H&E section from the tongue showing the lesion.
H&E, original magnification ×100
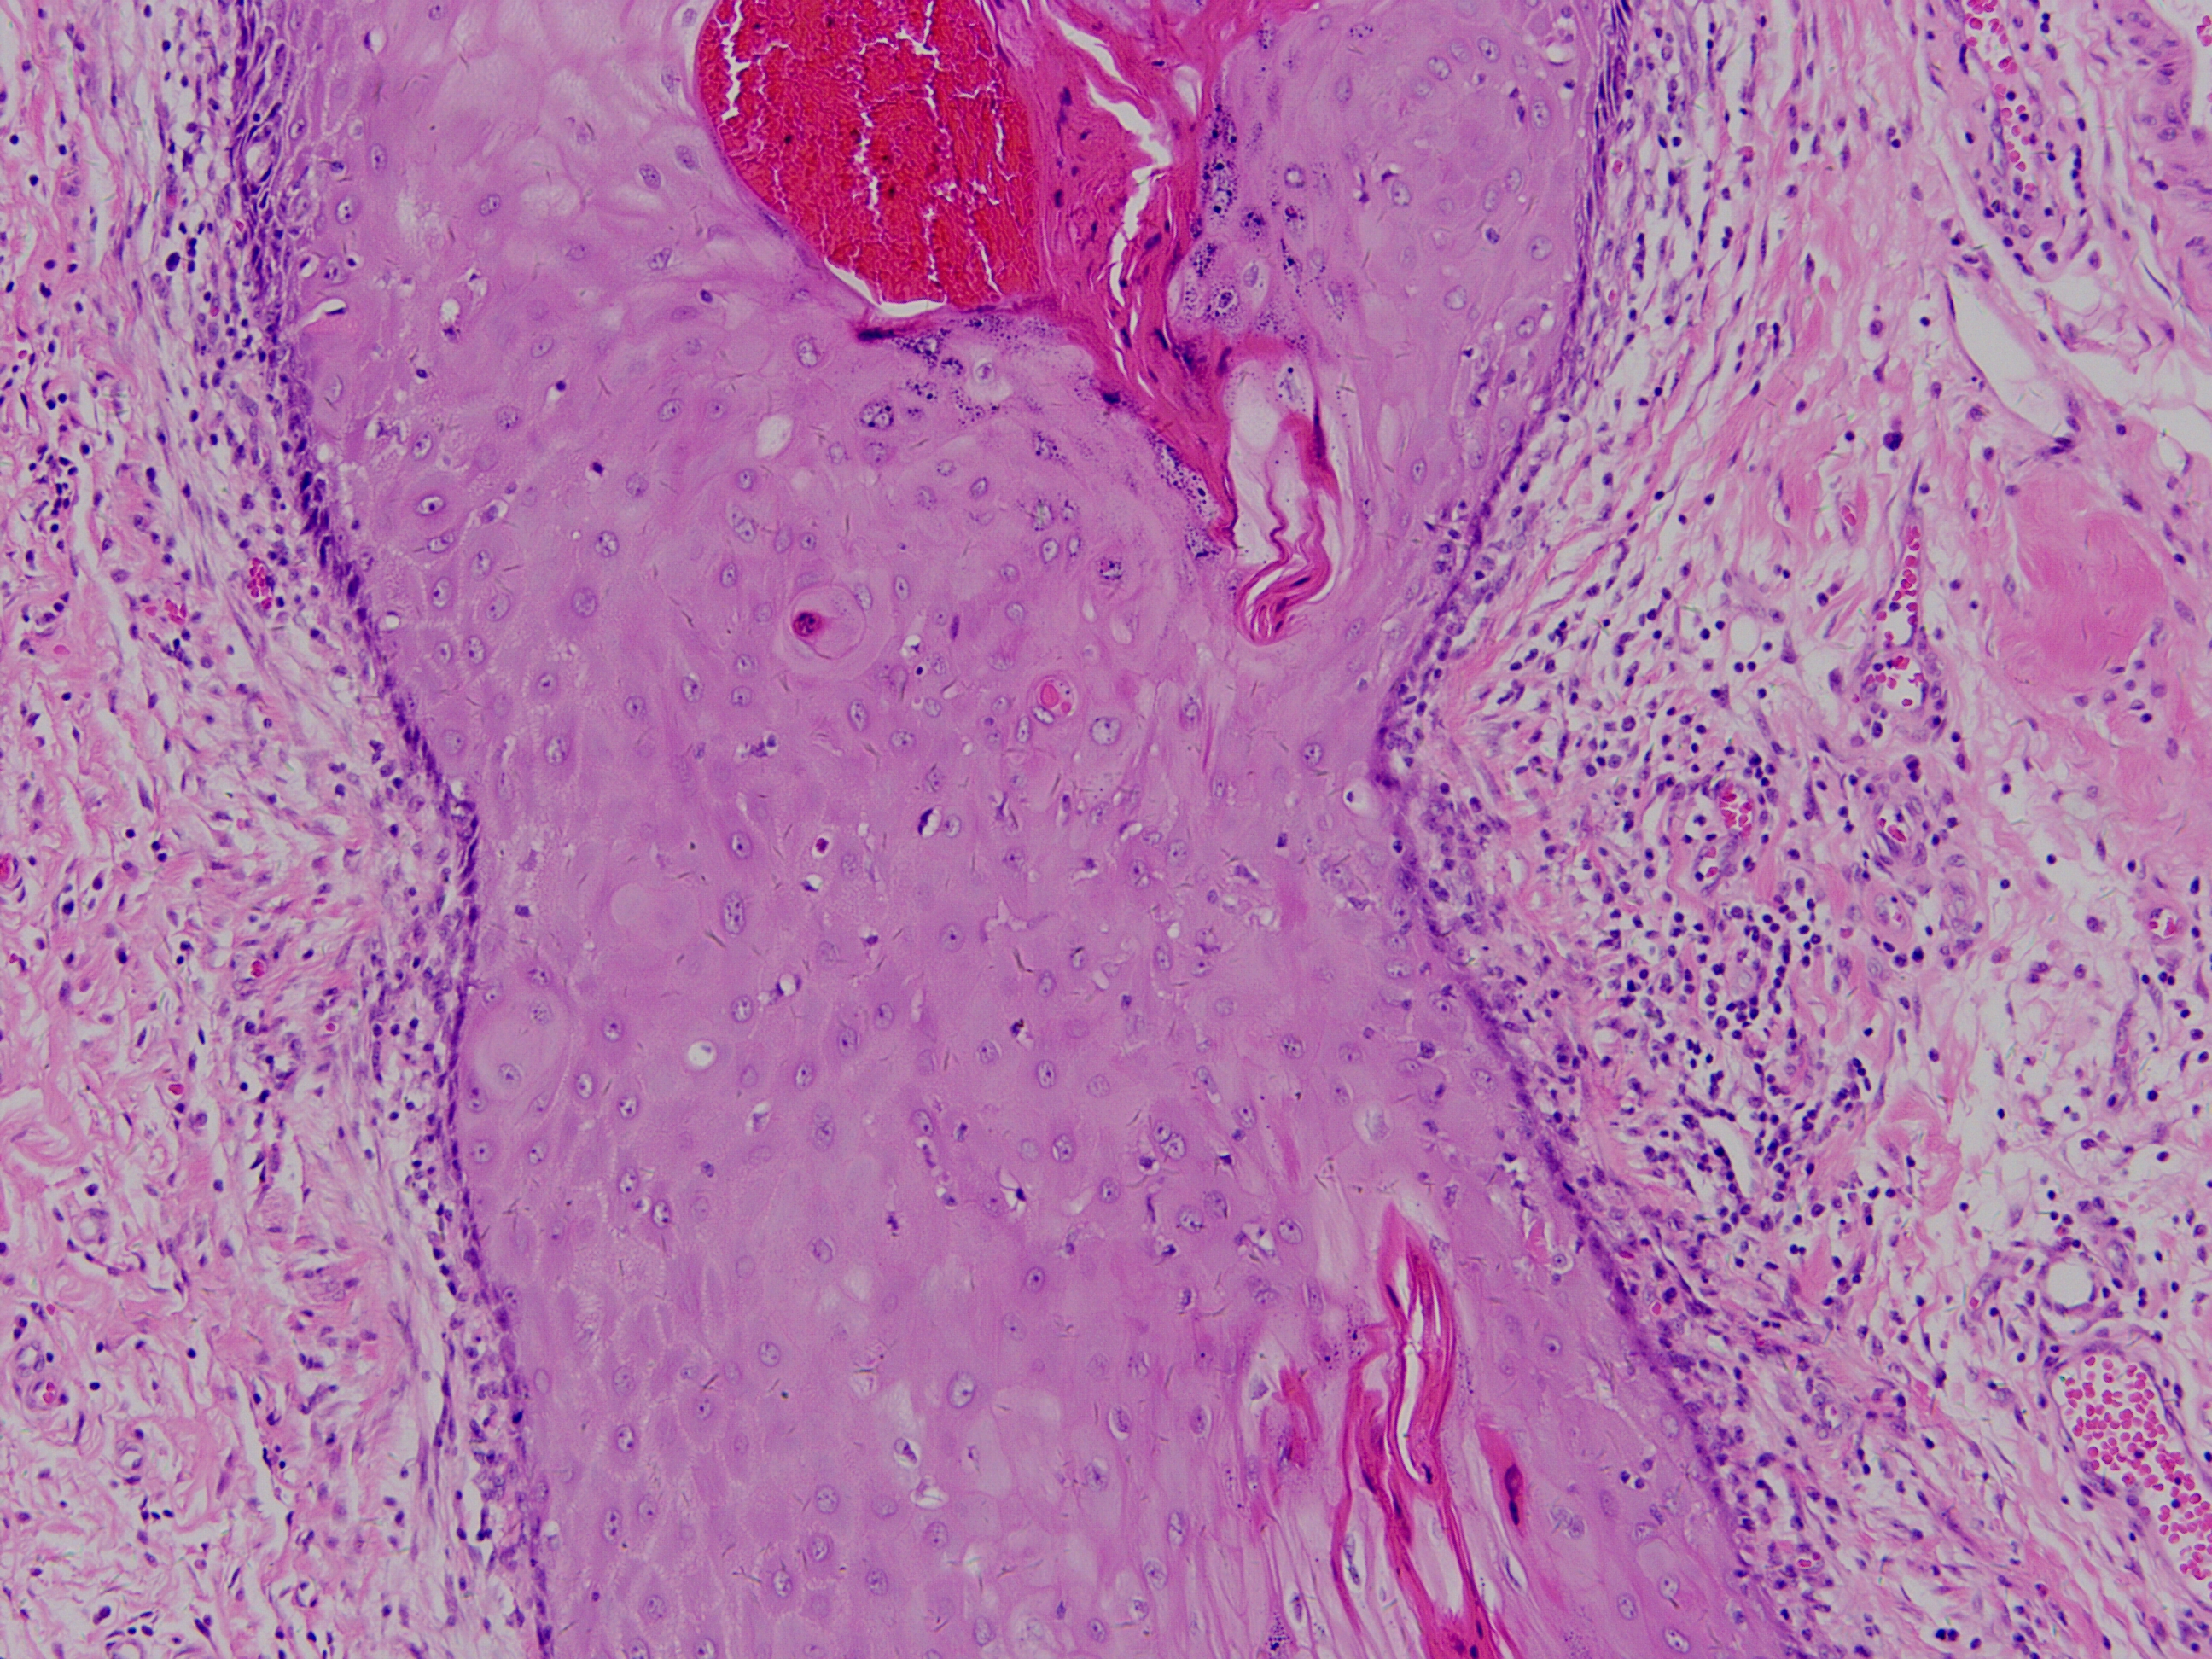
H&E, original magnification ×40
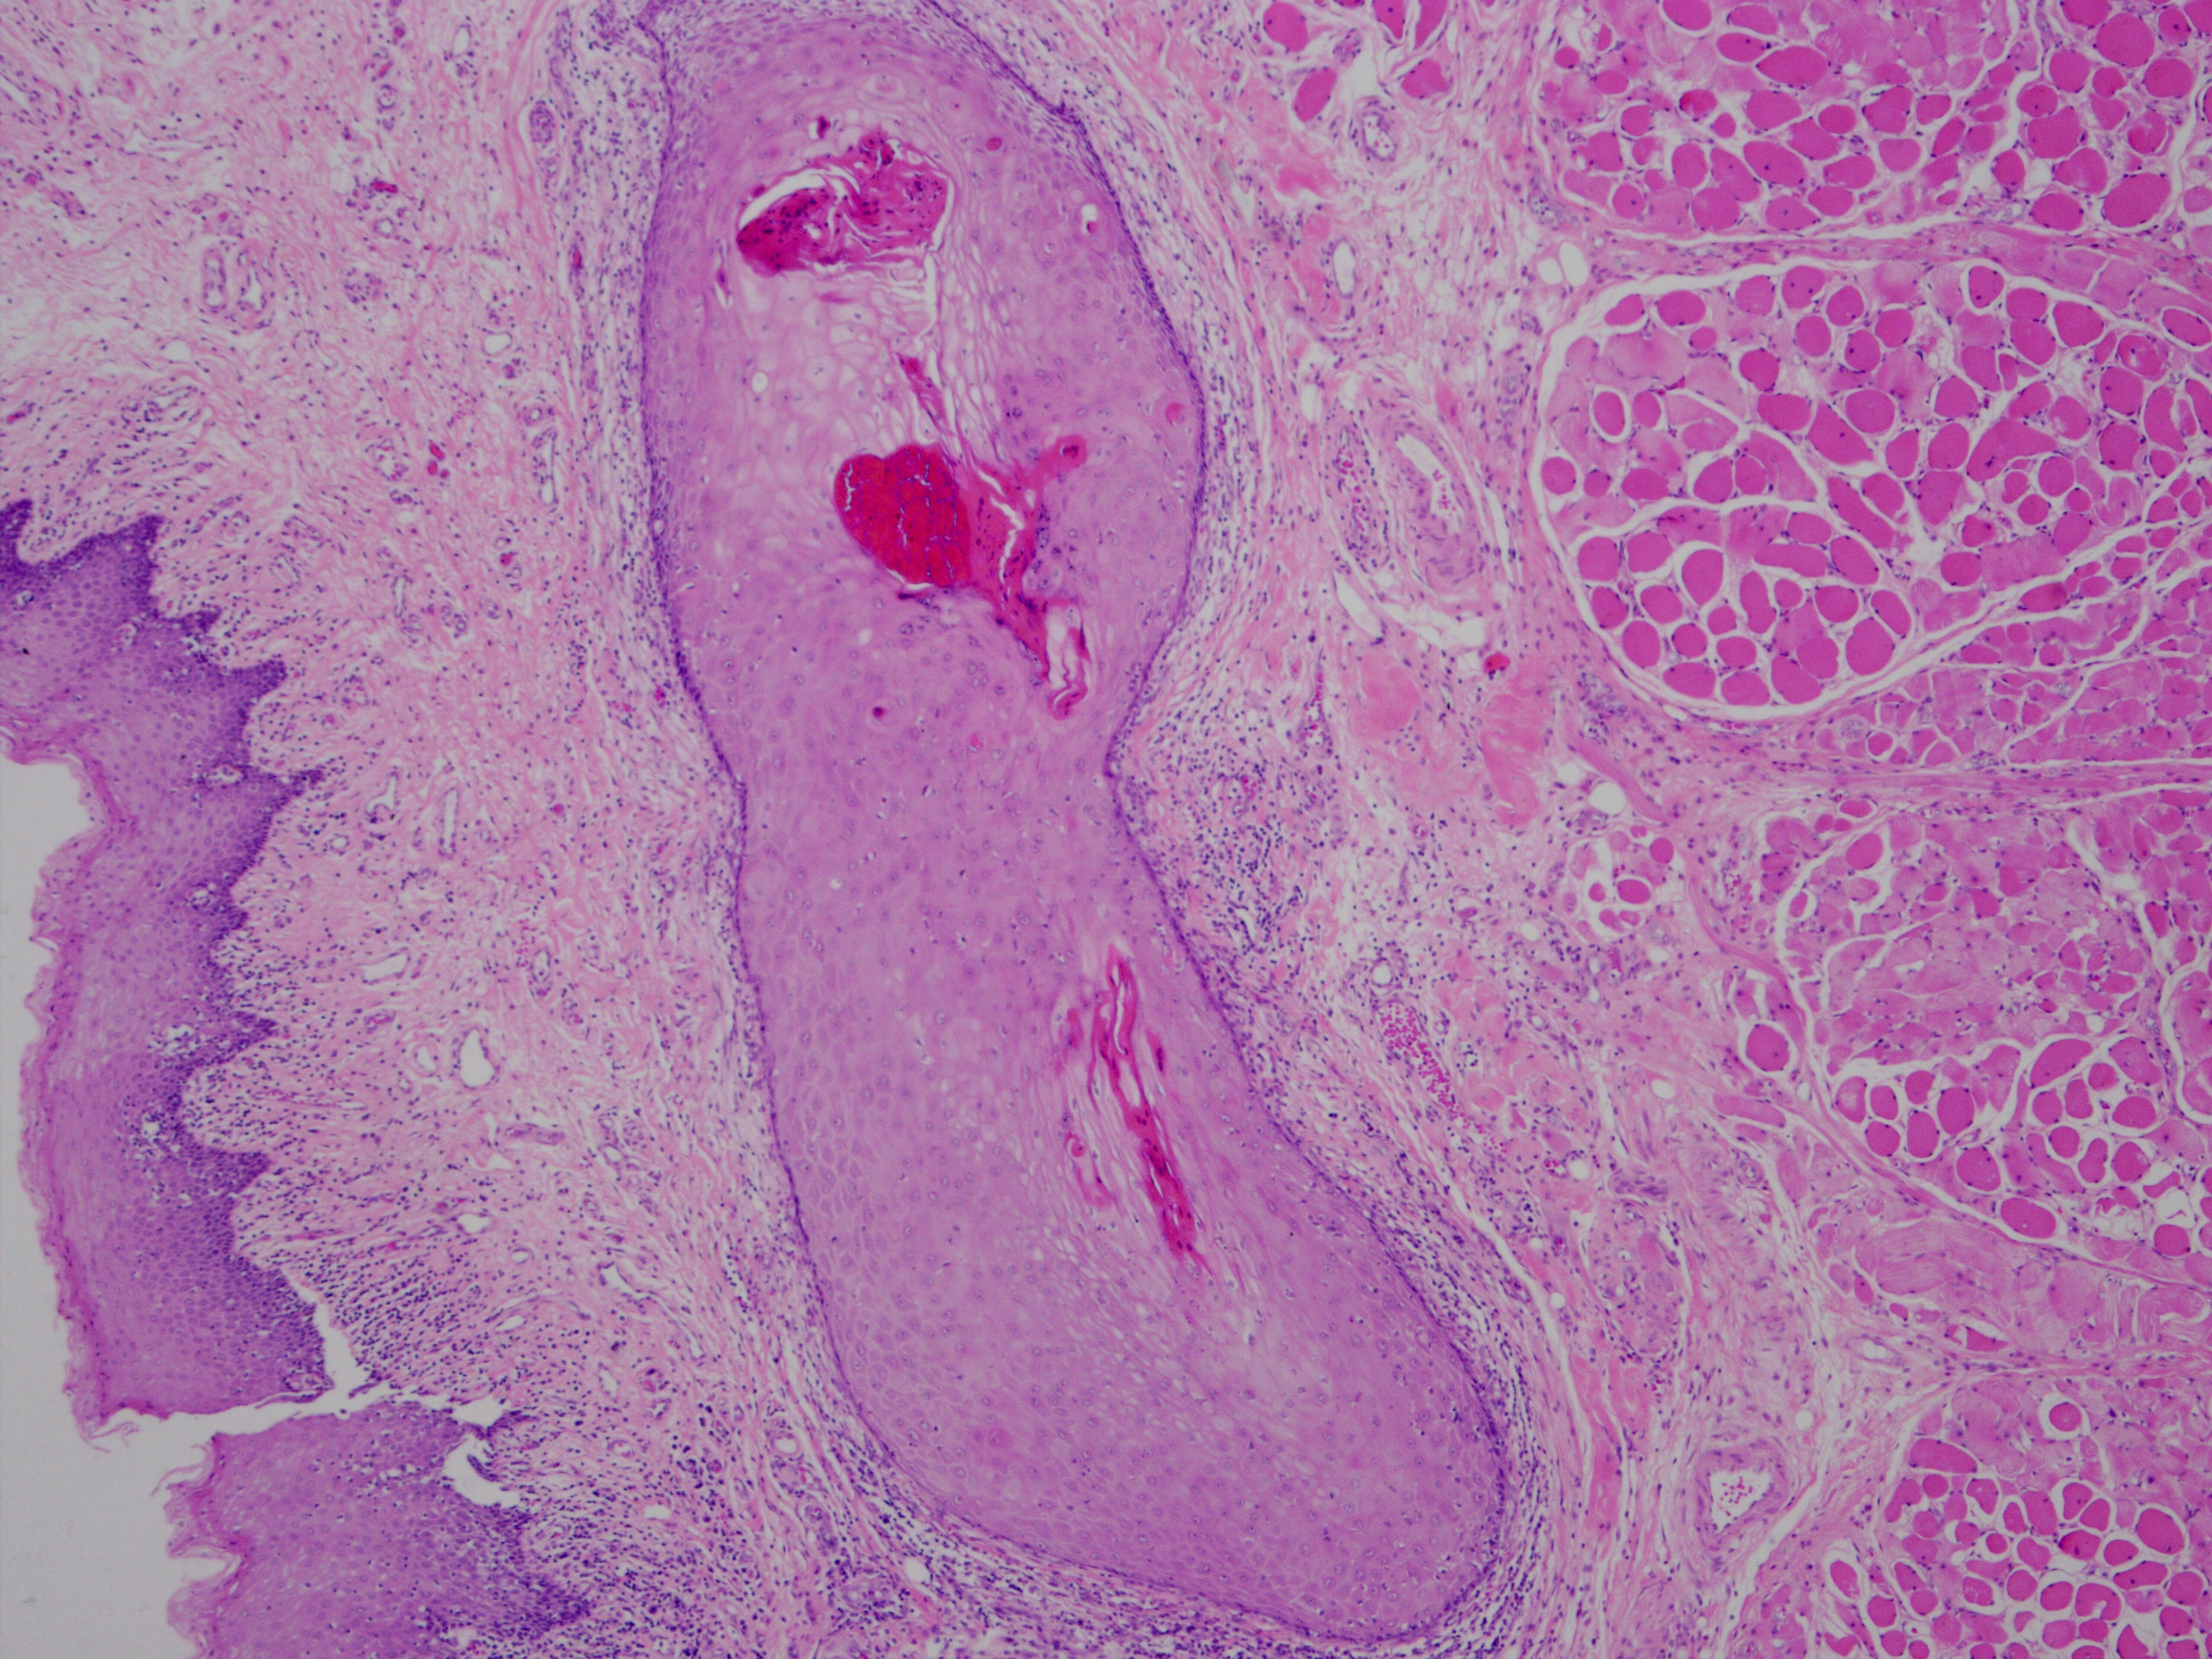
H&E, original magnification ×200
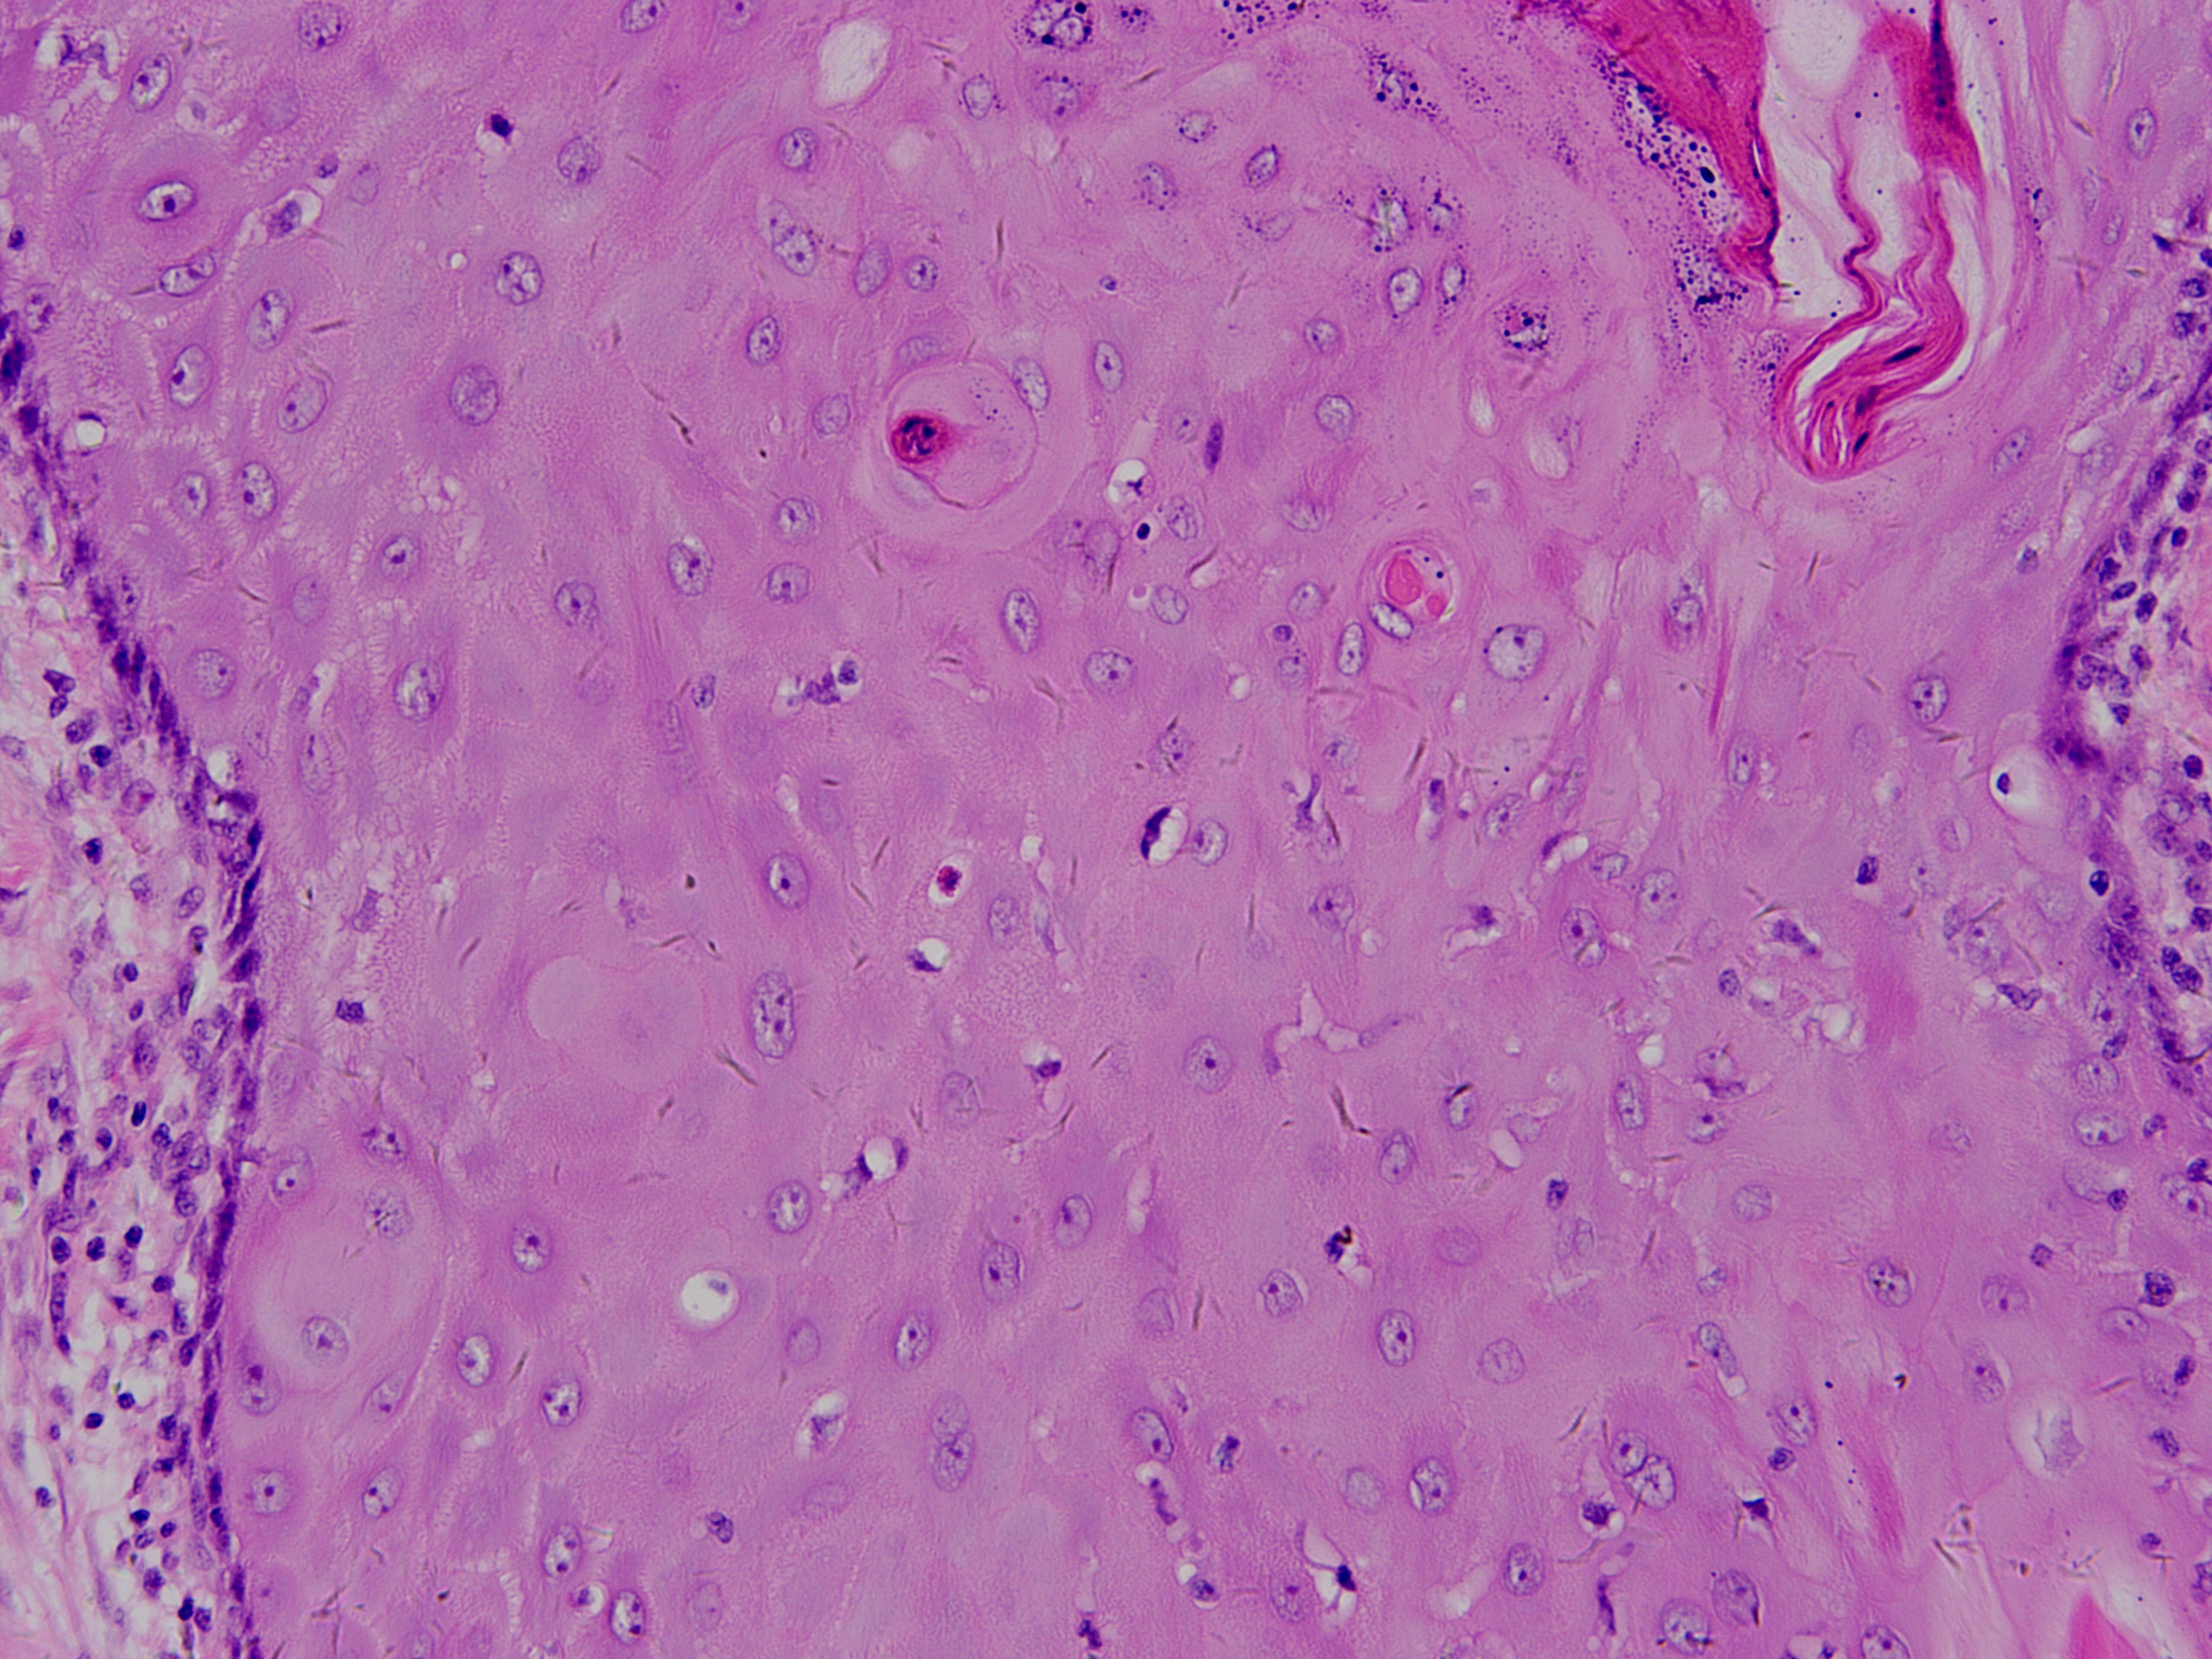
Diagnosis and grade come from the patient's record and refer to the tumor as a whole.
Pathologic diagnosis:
Squamous cell carcinoma (SCC), moderately differentiated.